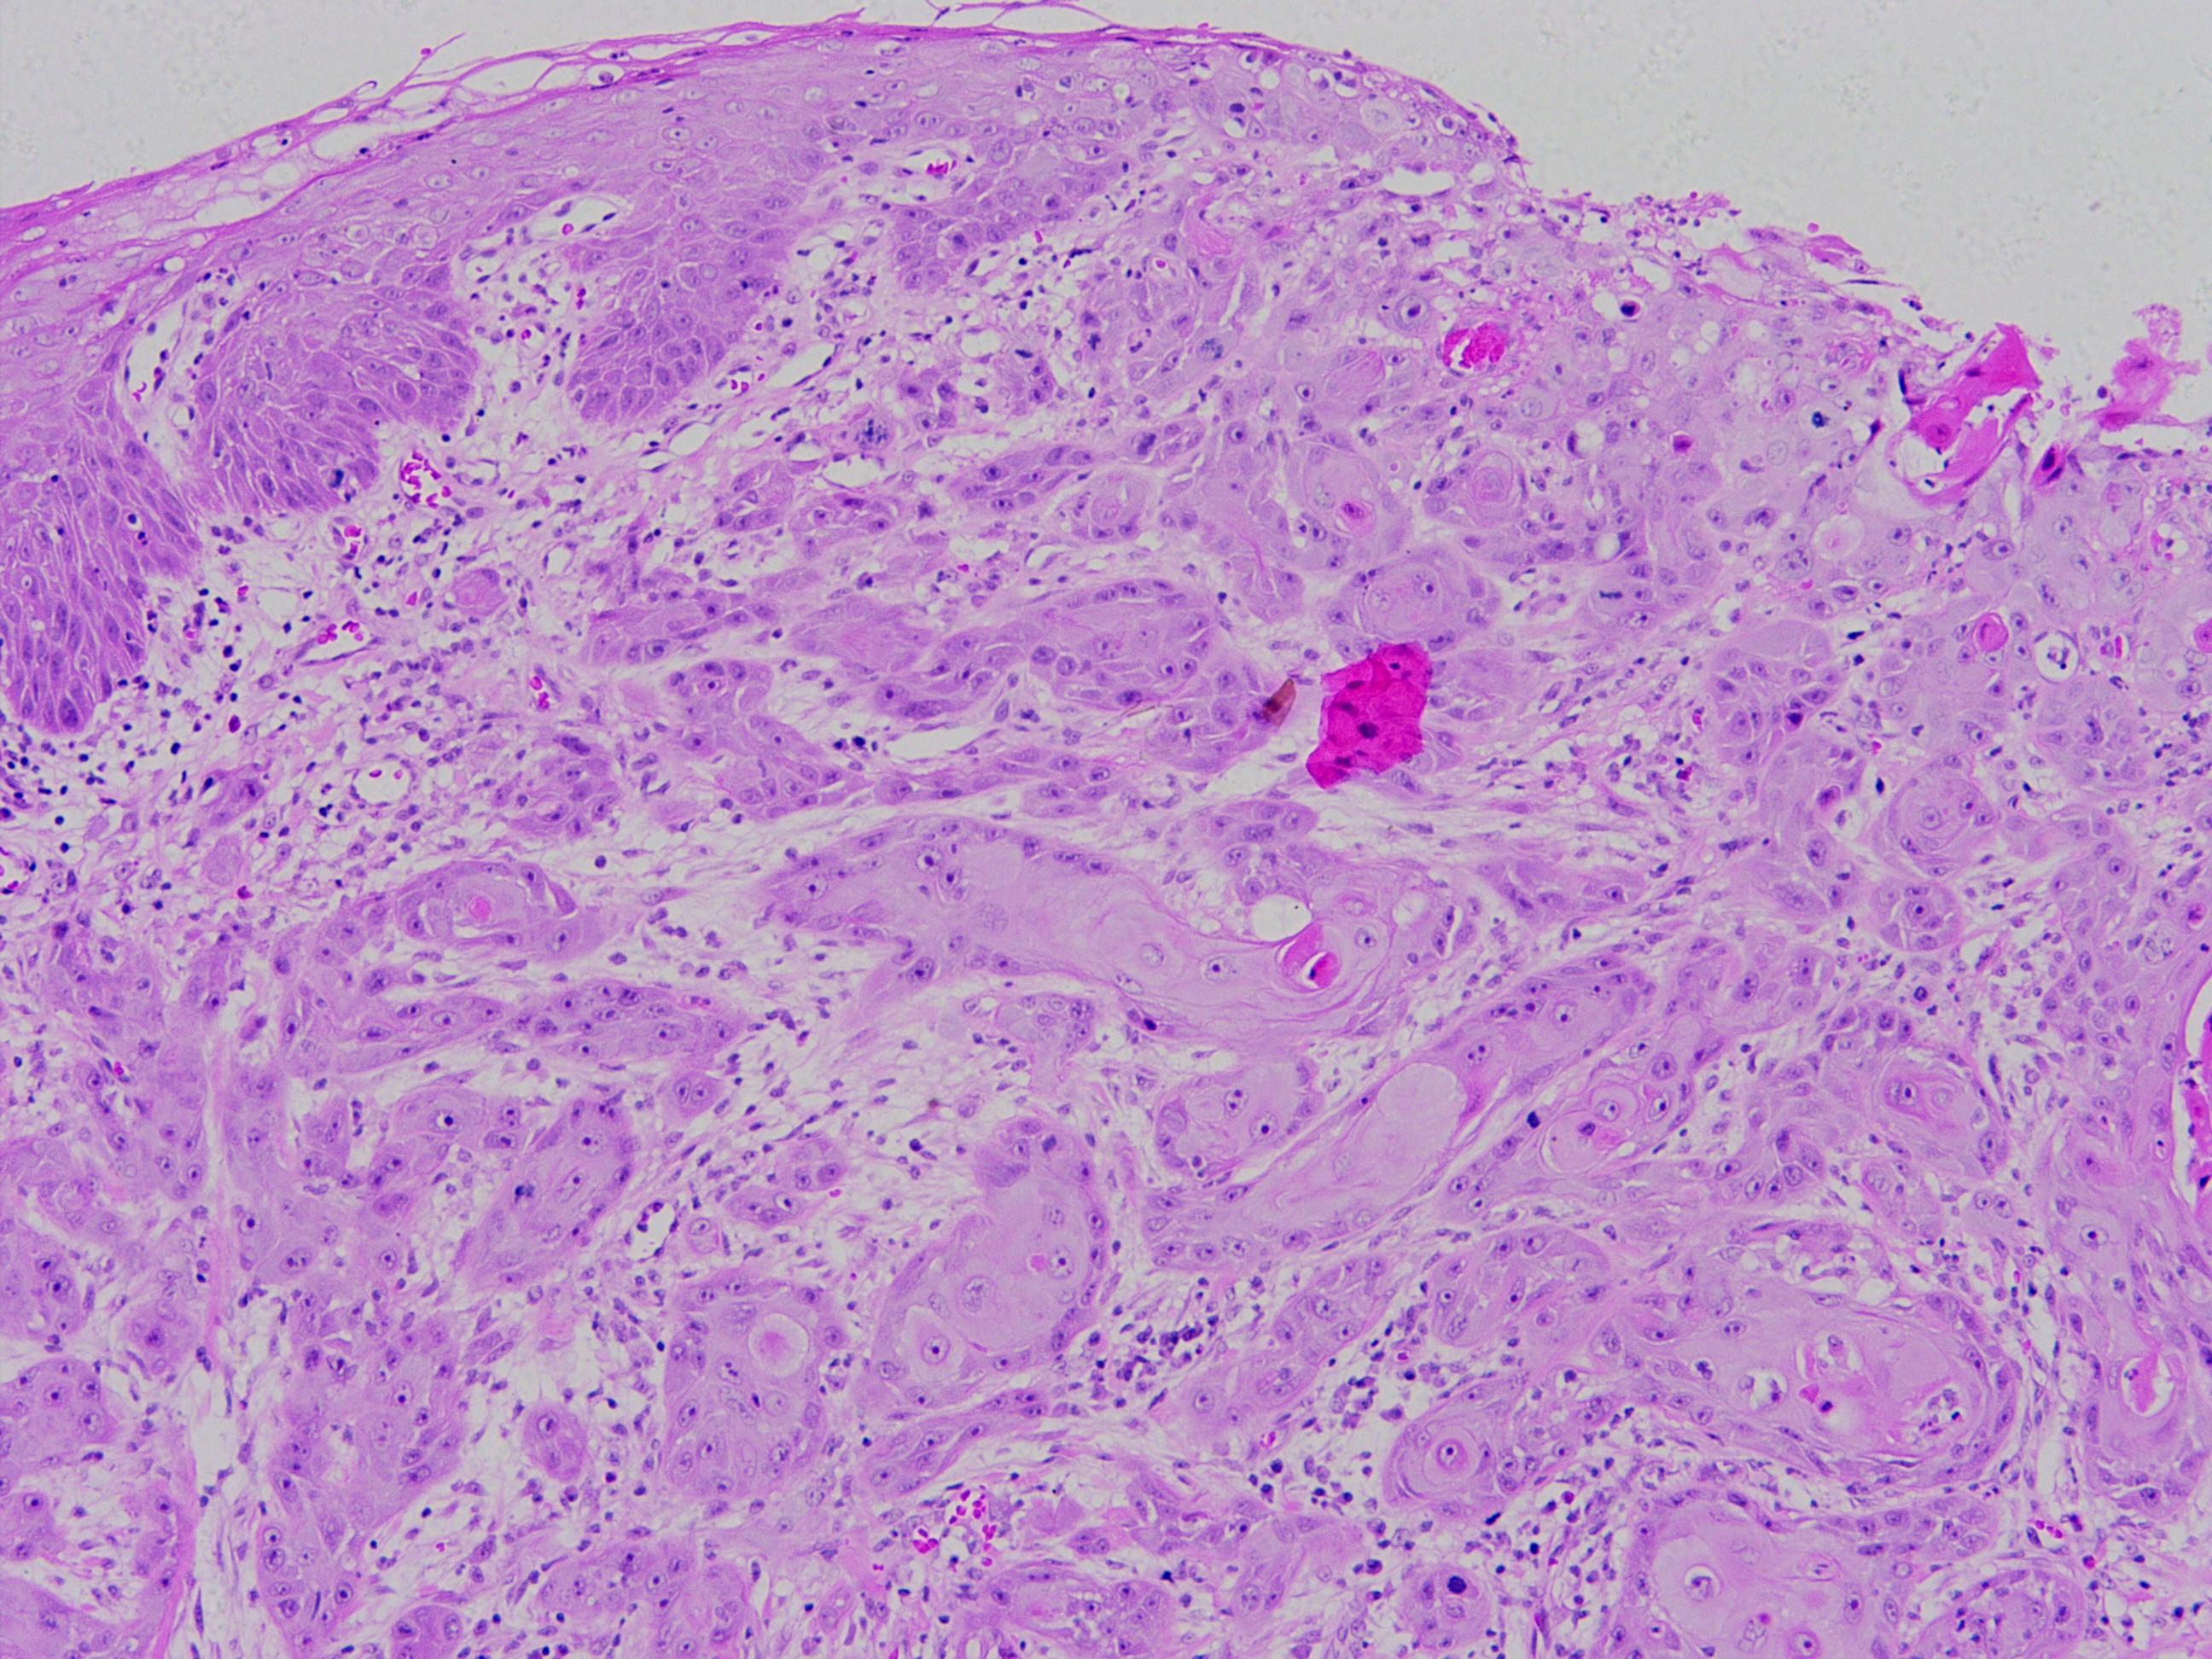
View 1: original magnification ×100.
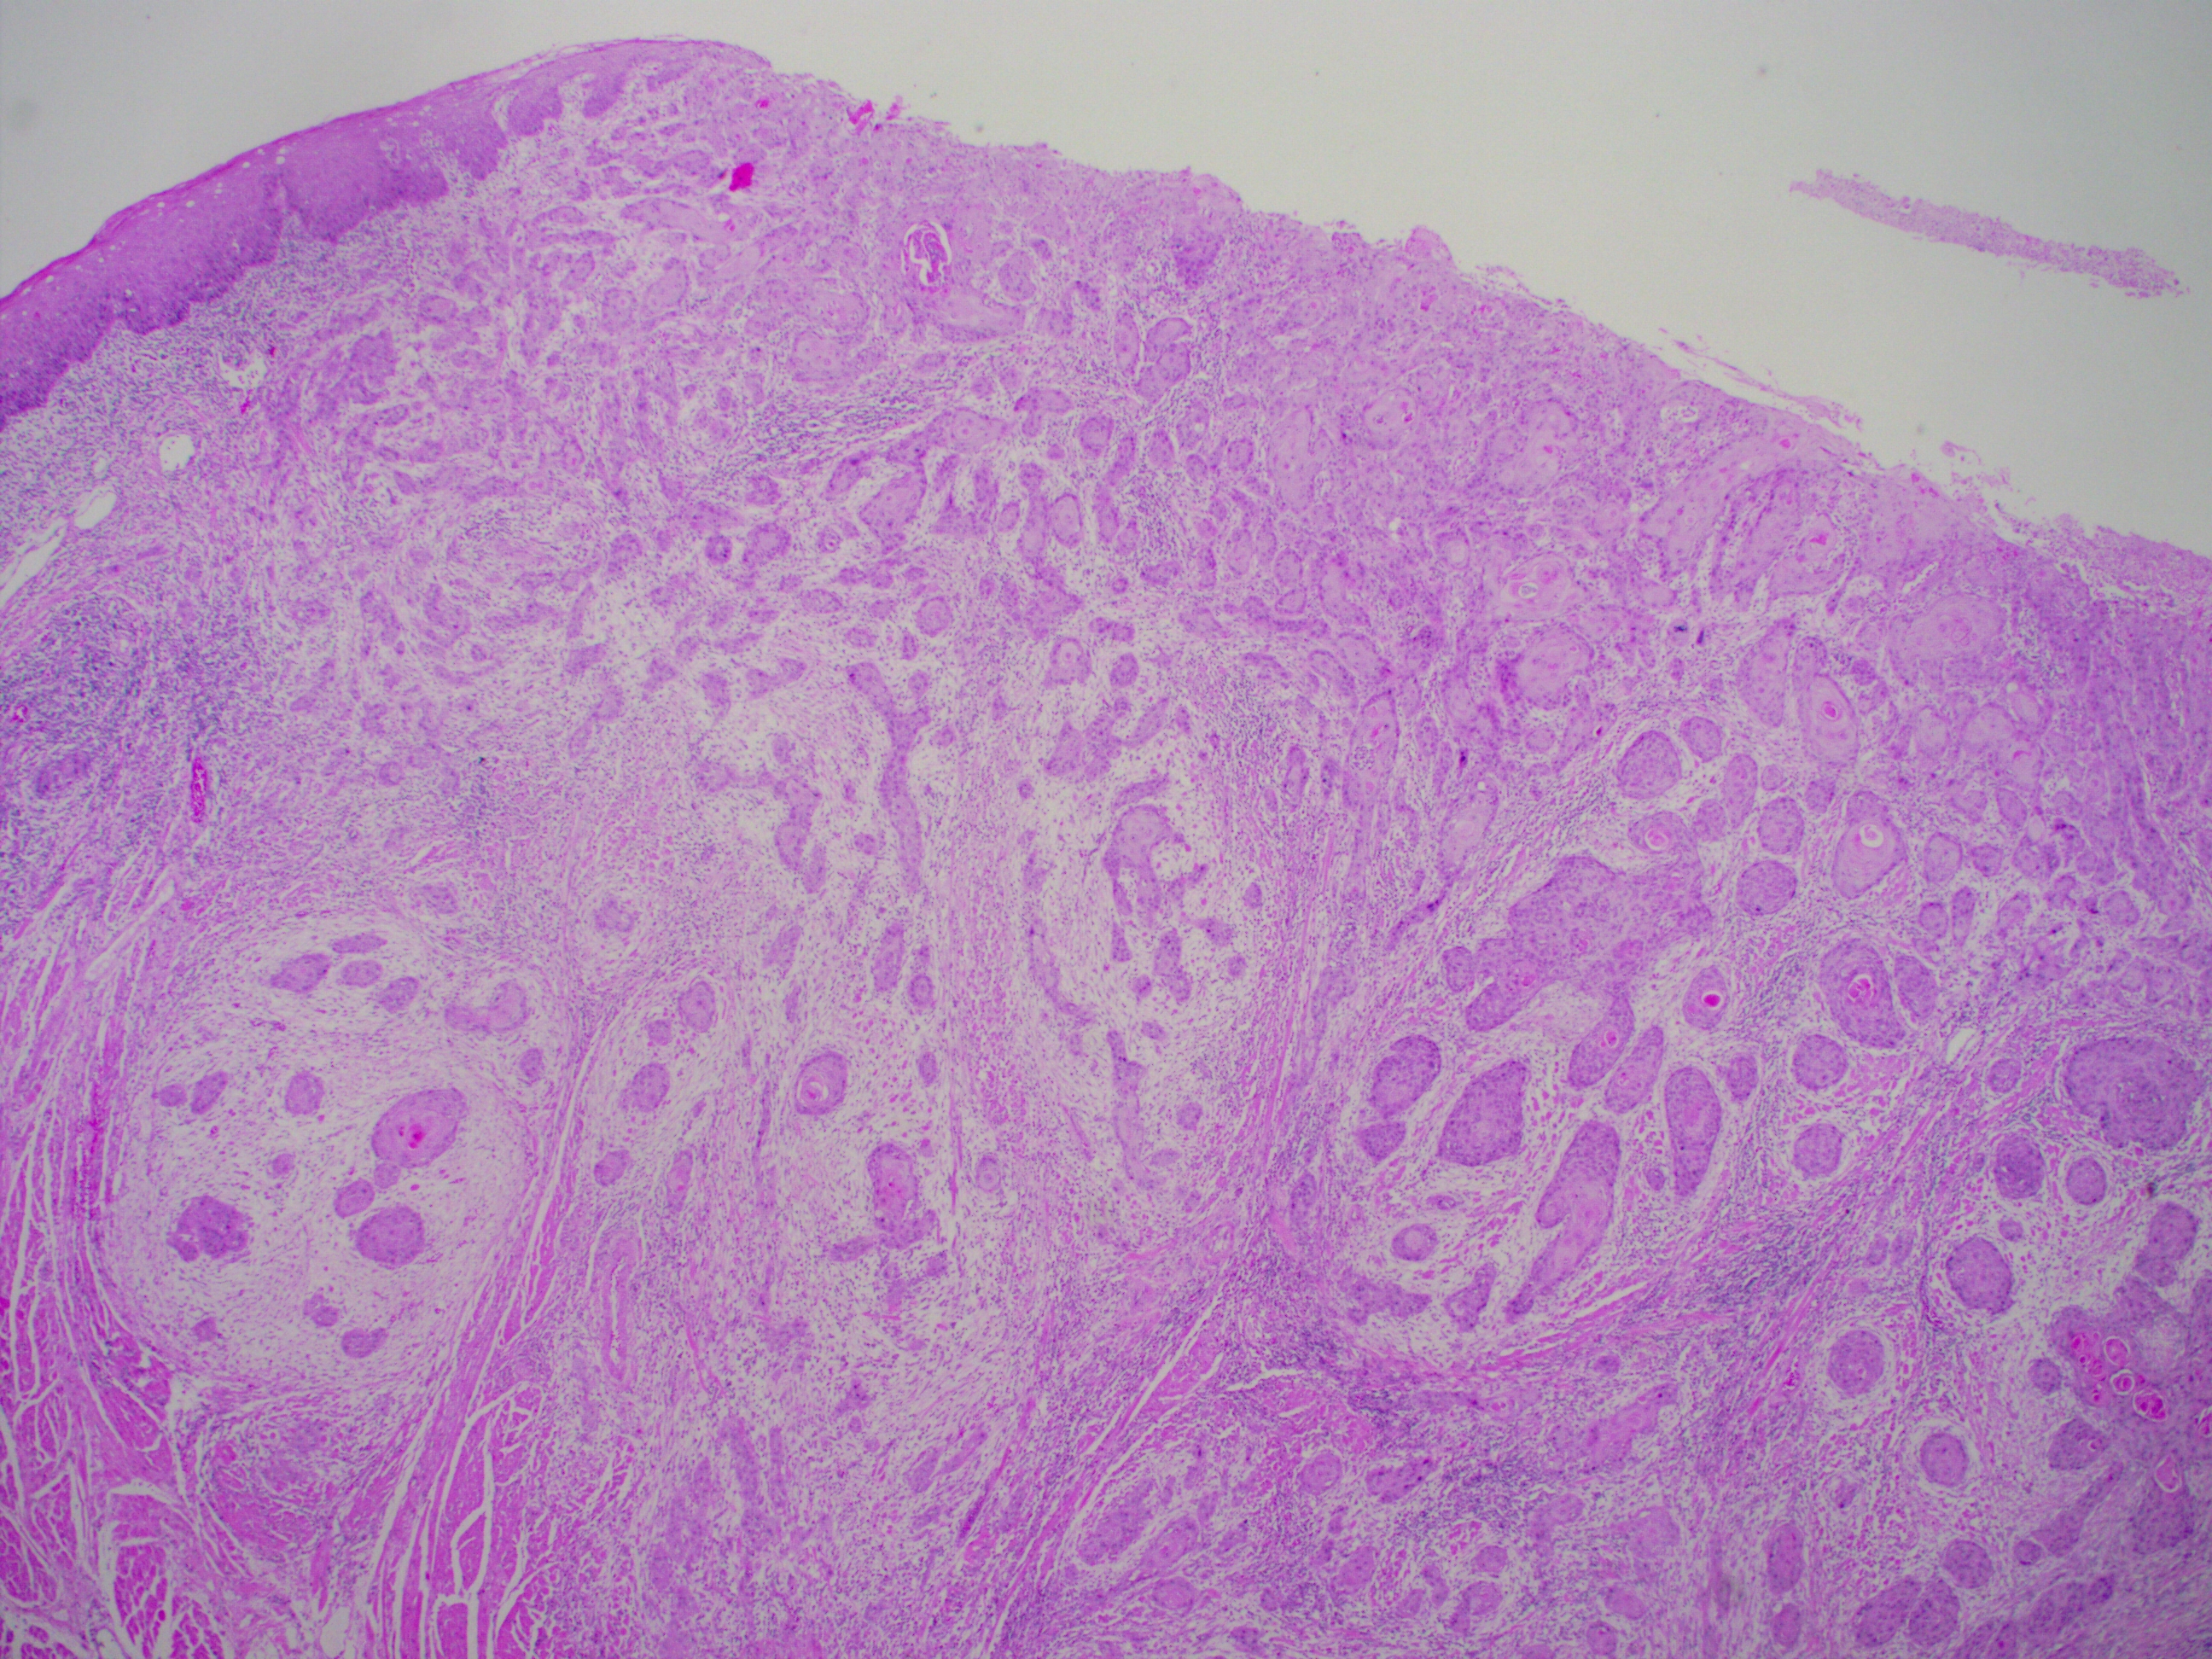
View 2: original magnification ×20.
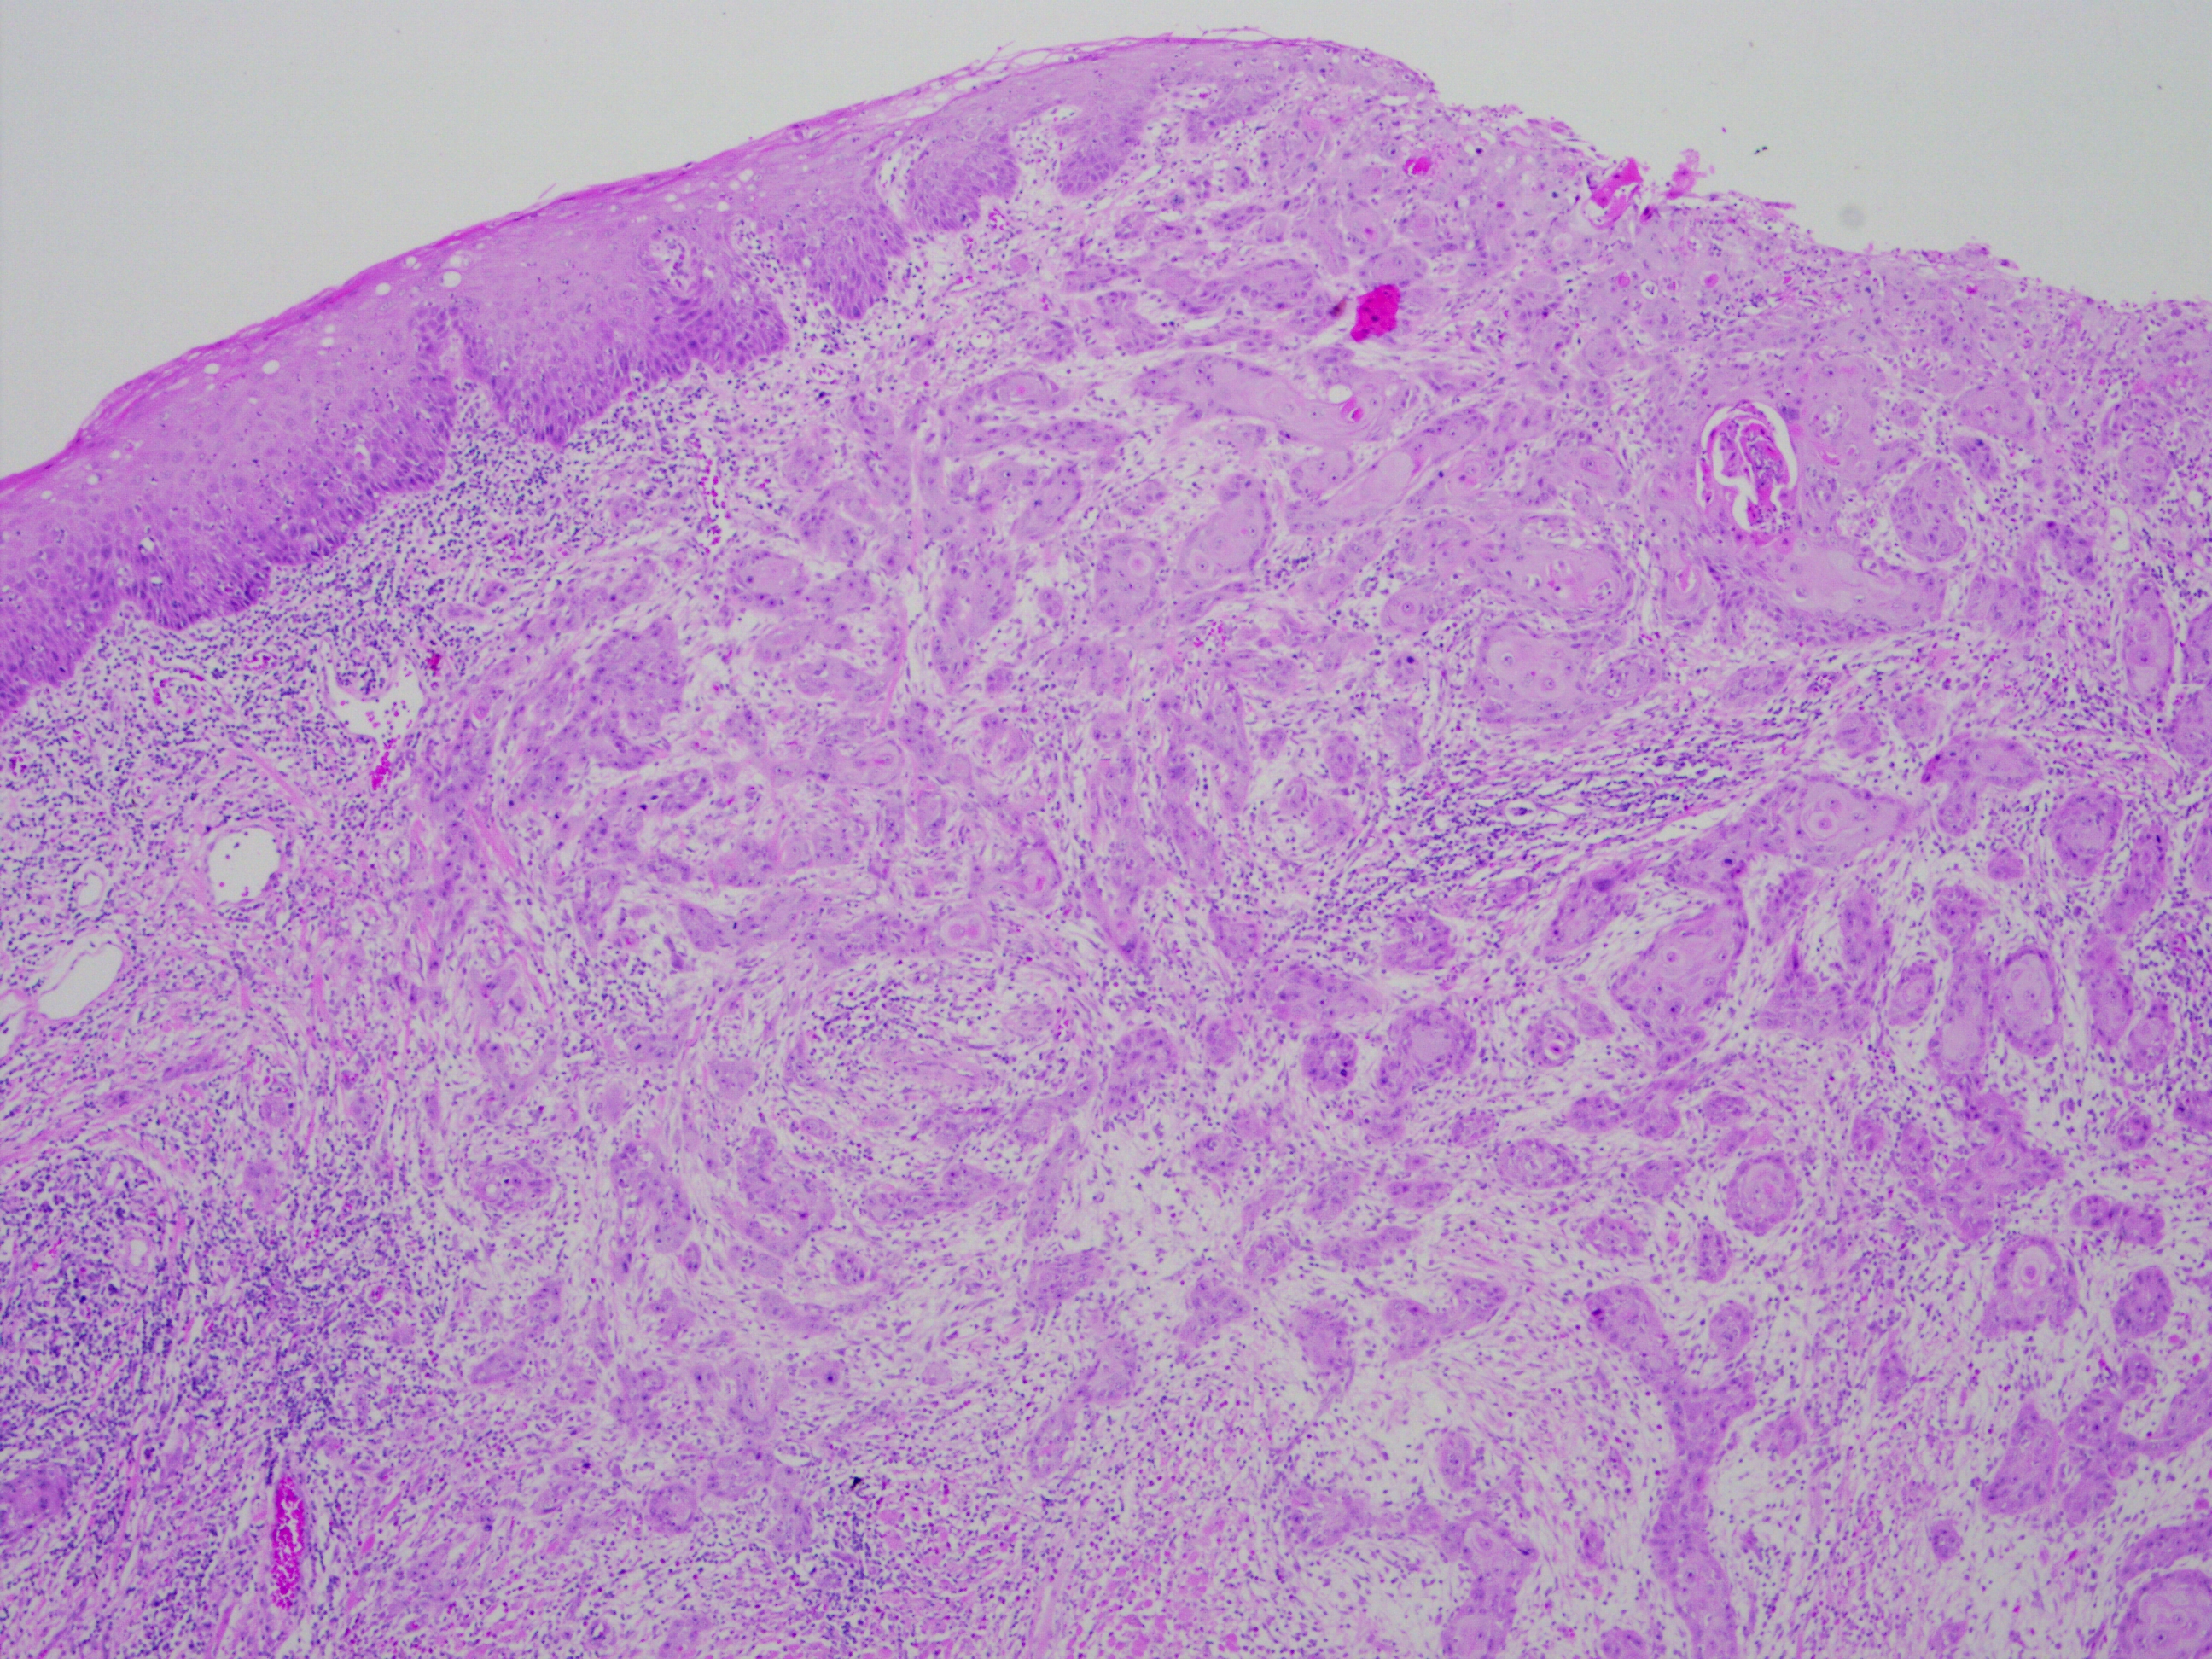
View 3: original magnification ×40.
Hematoxylin and eosin section from the tongue, with the lesion photographed through the microscope.
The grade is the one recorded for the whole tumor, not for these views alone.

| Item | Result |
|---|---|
| Diagnosis | oral squamous cell carcinoma |
| Differentiation | moderately differentiated |